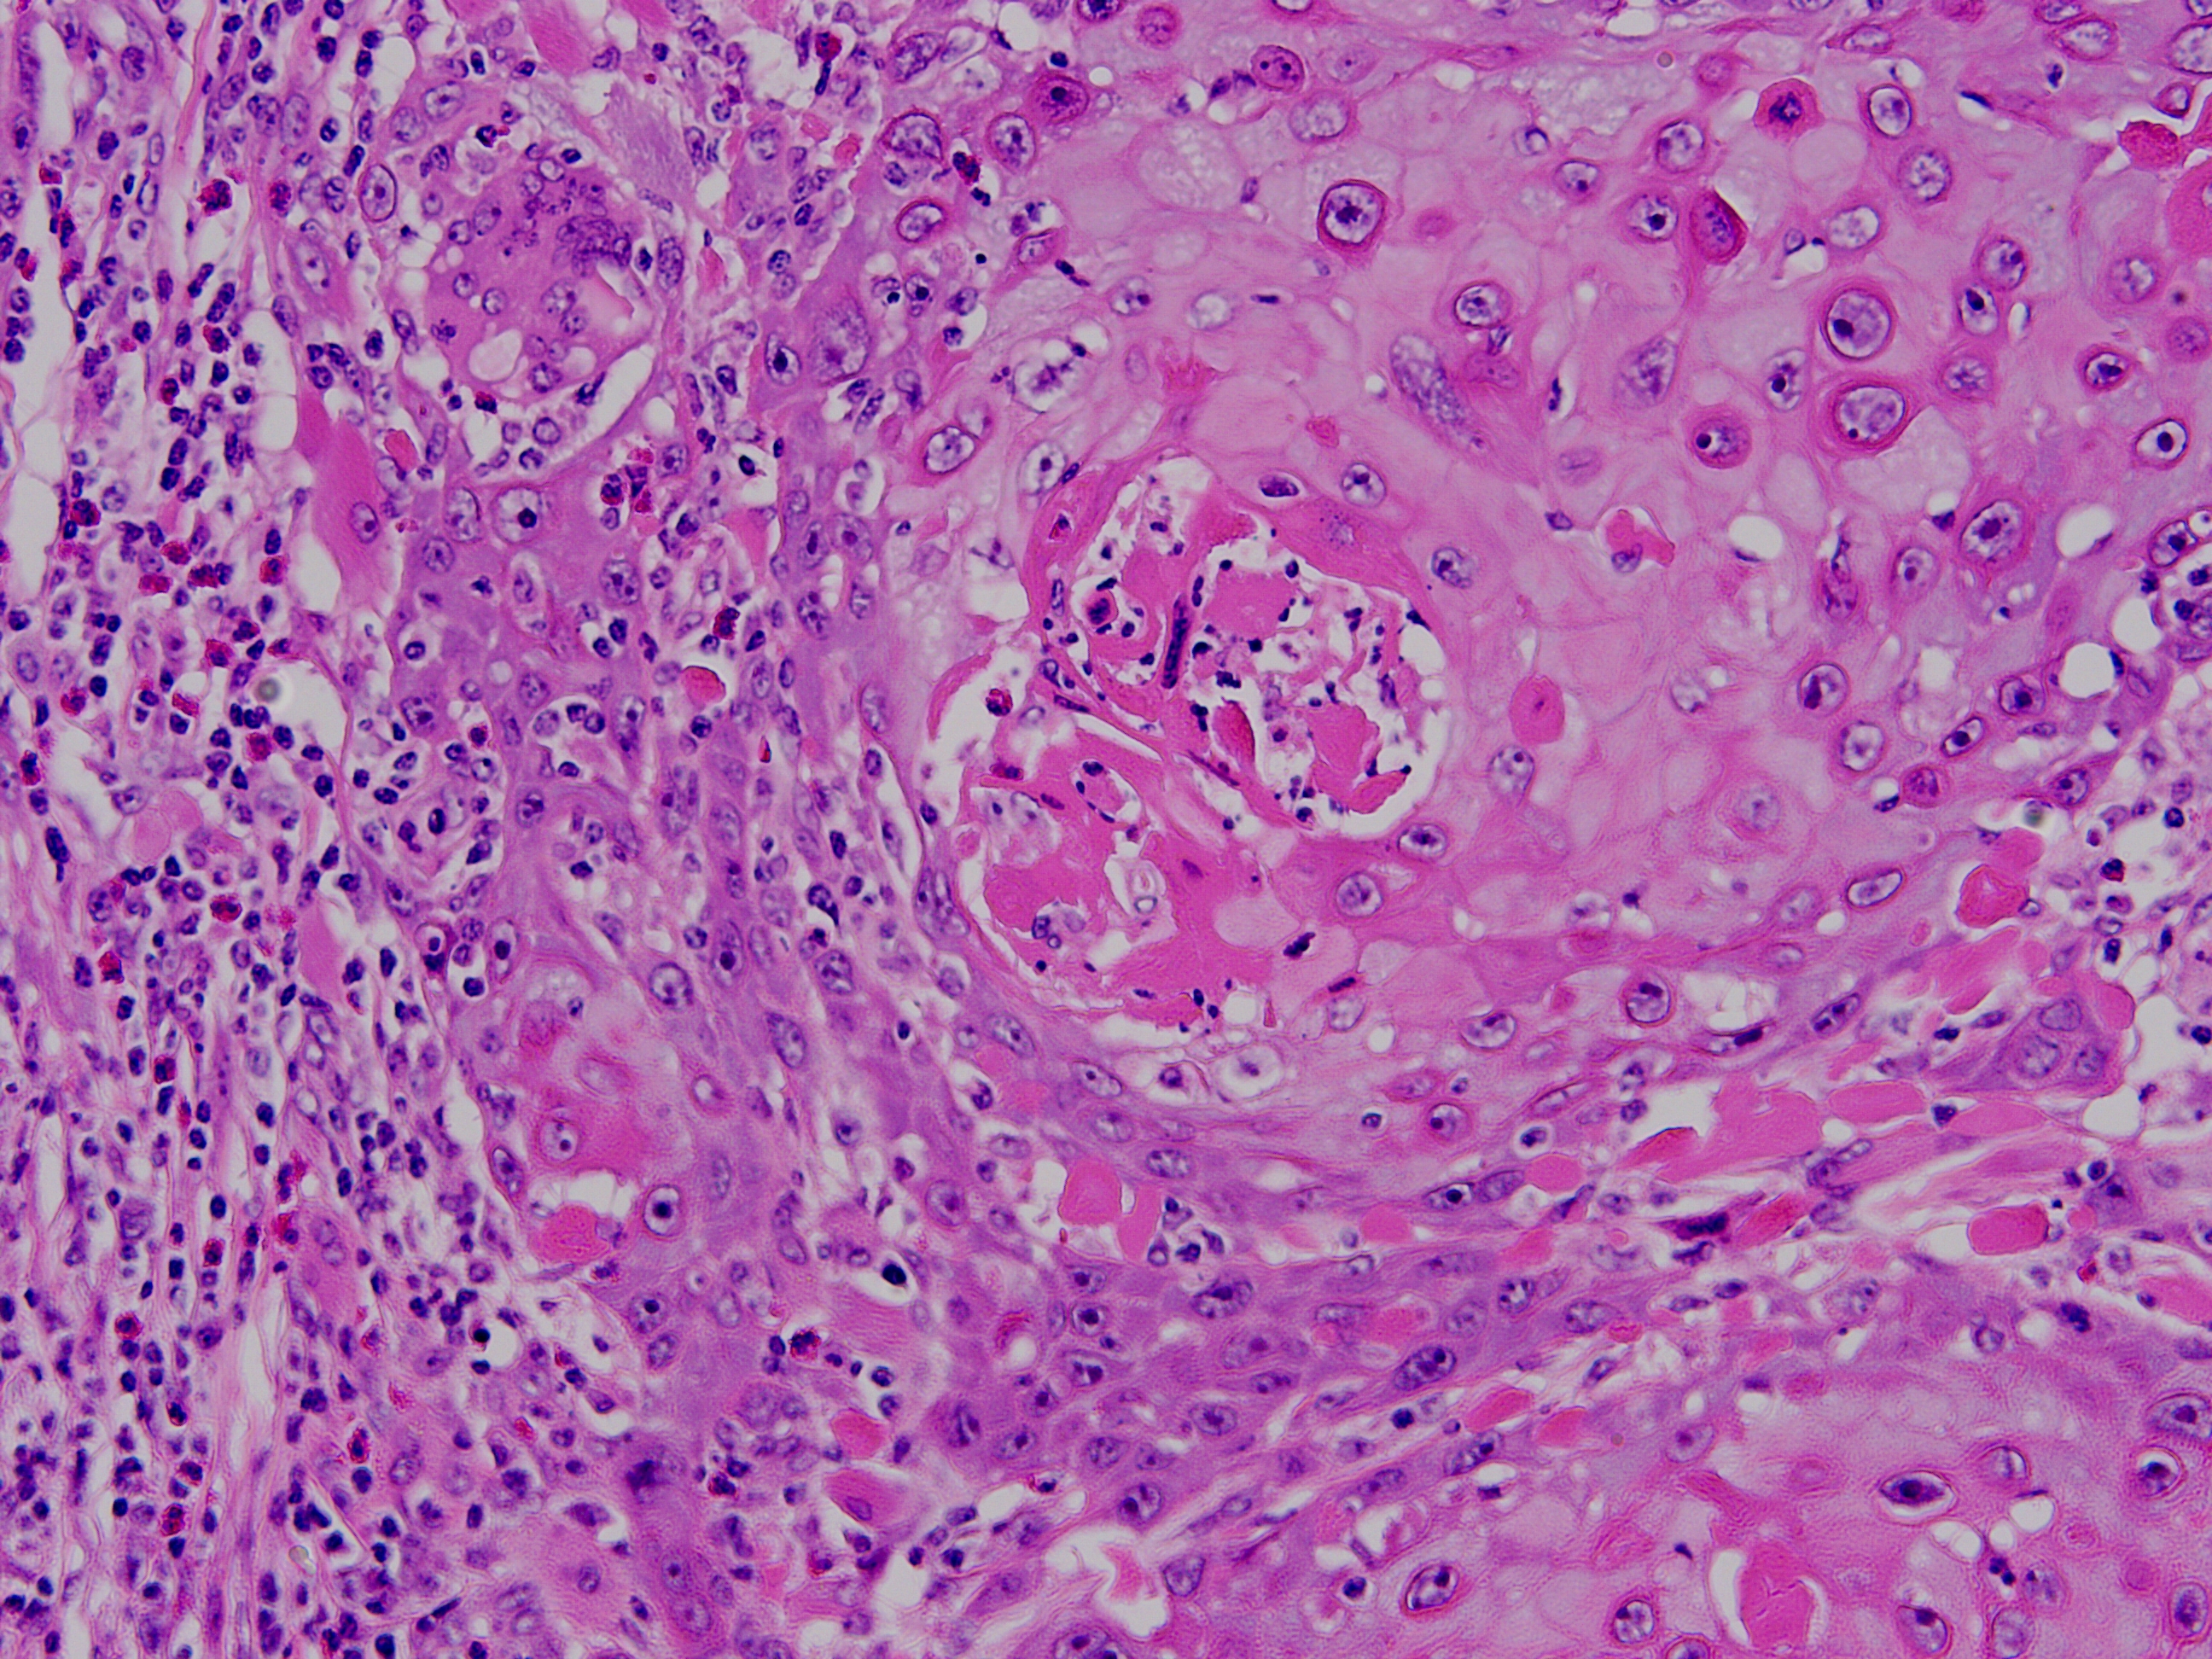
(H&E, 20x objective)
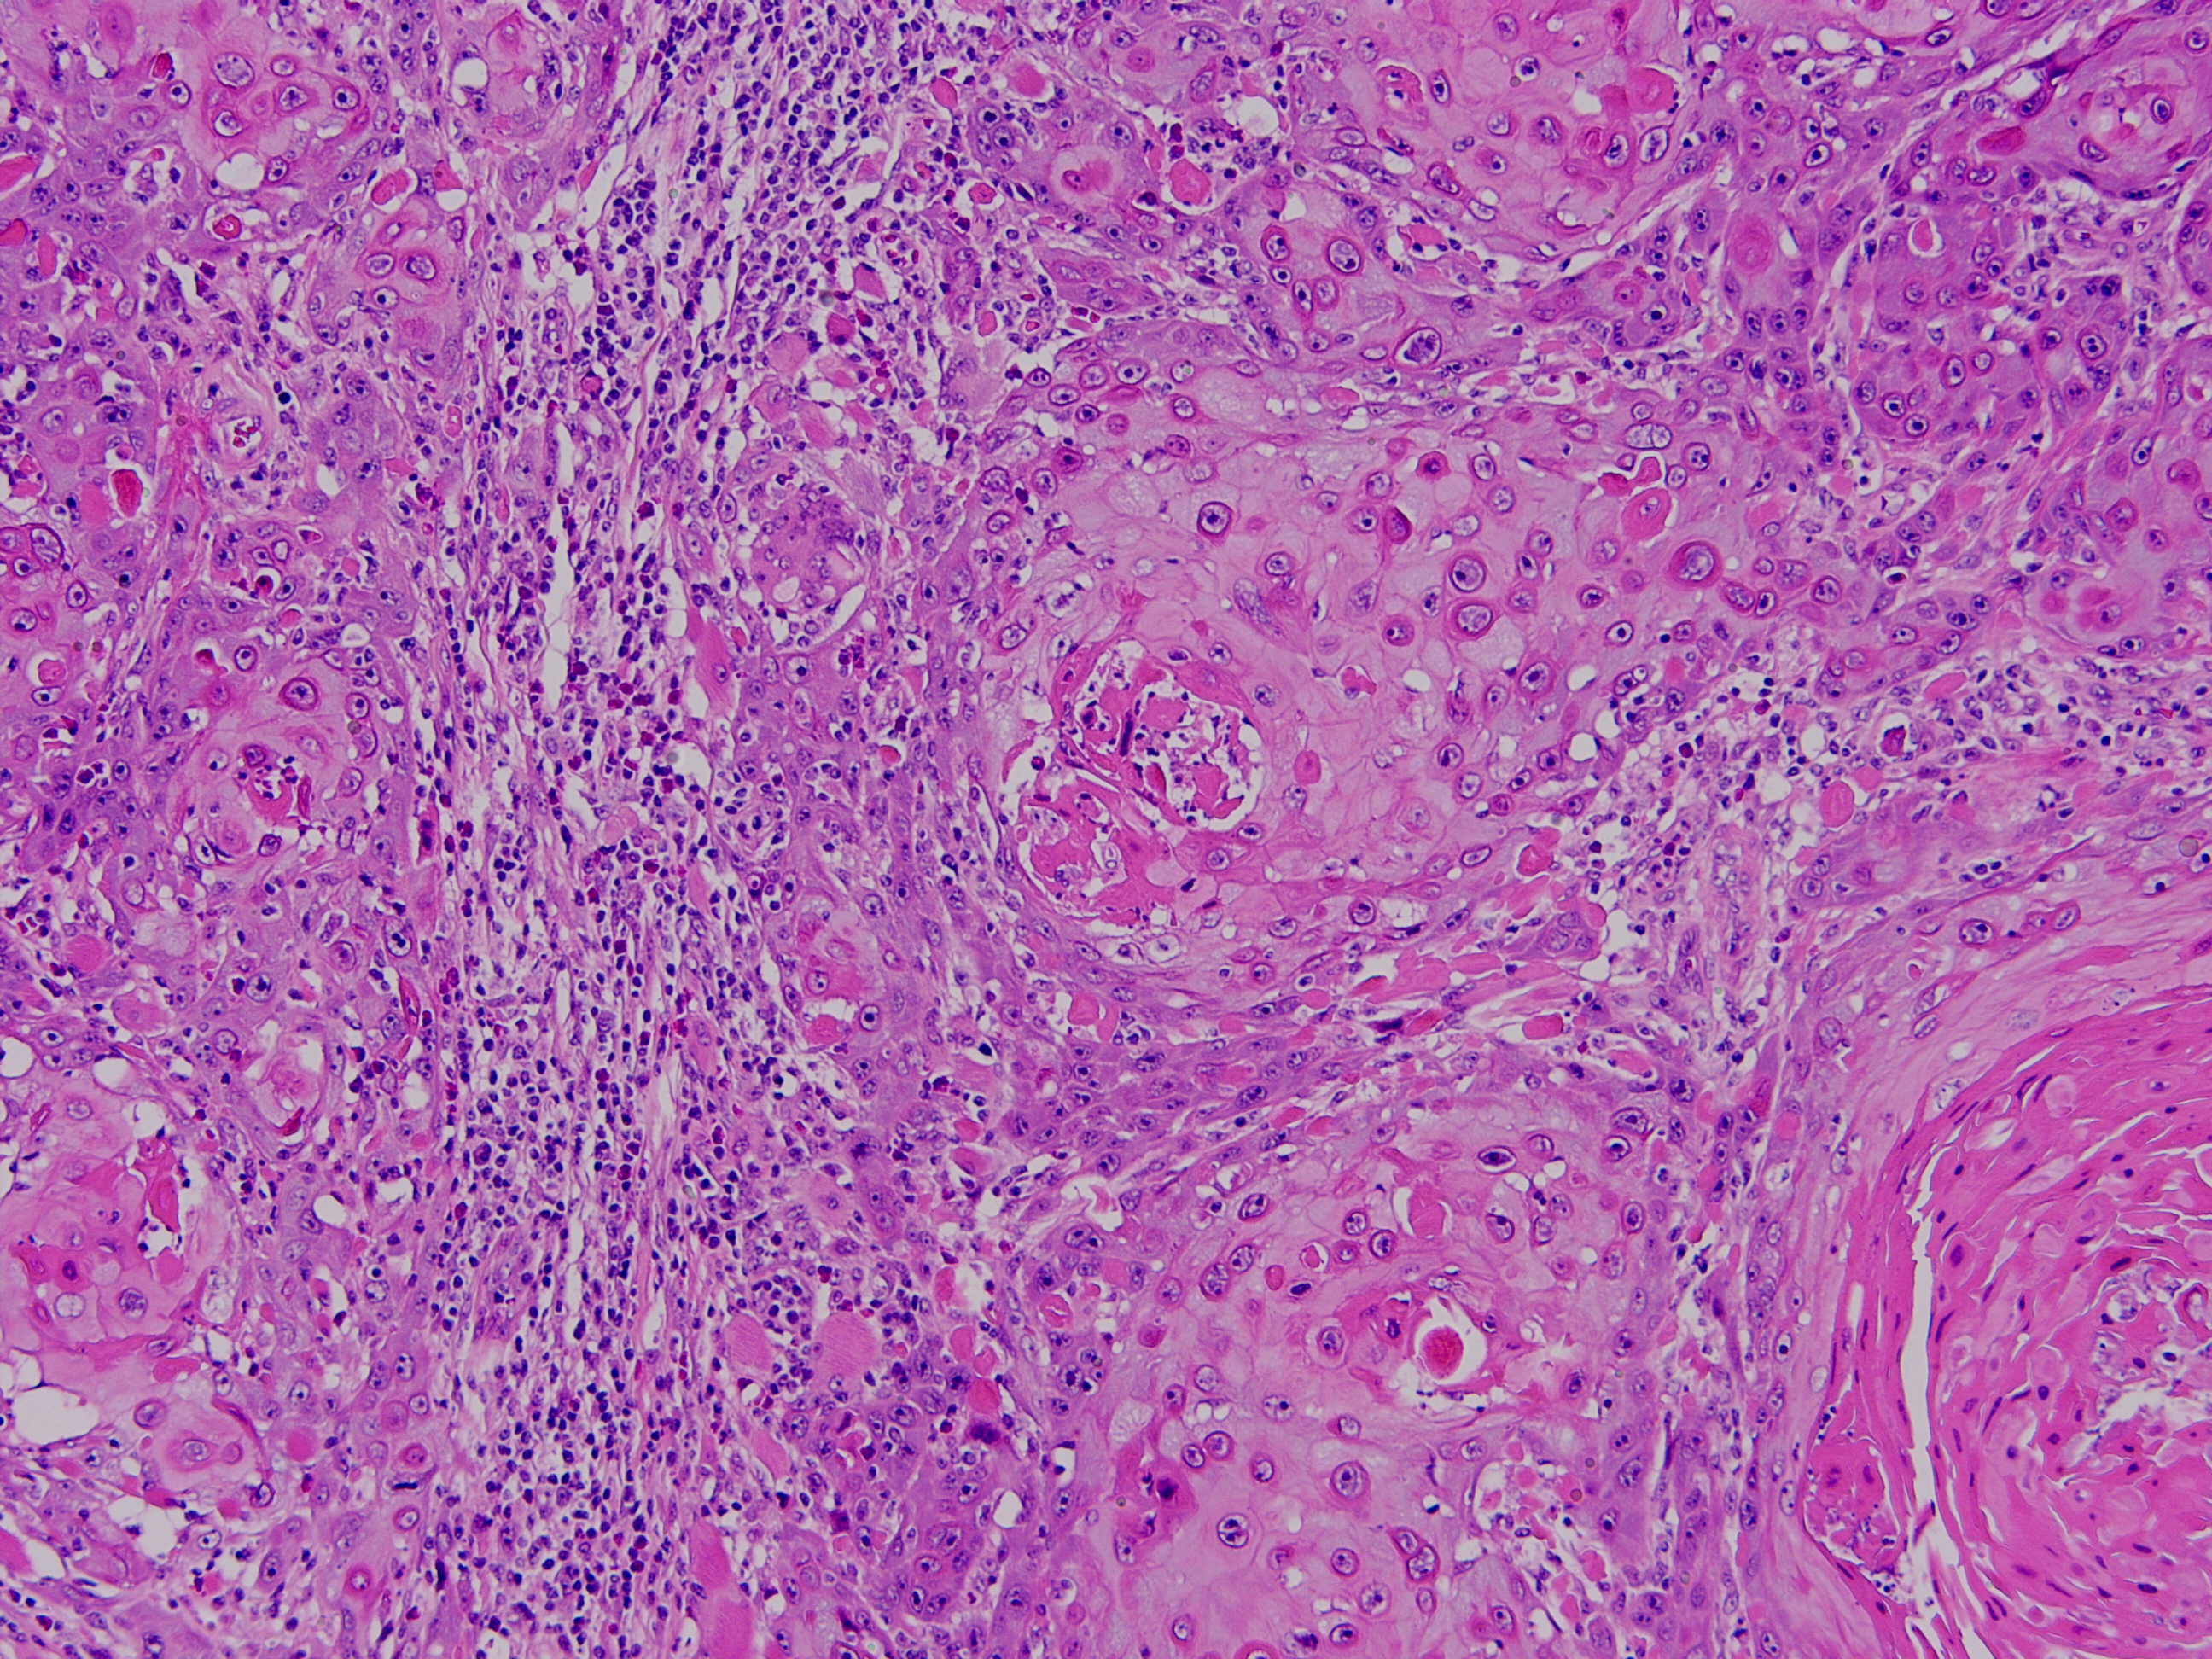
(H&E, 10x objective)
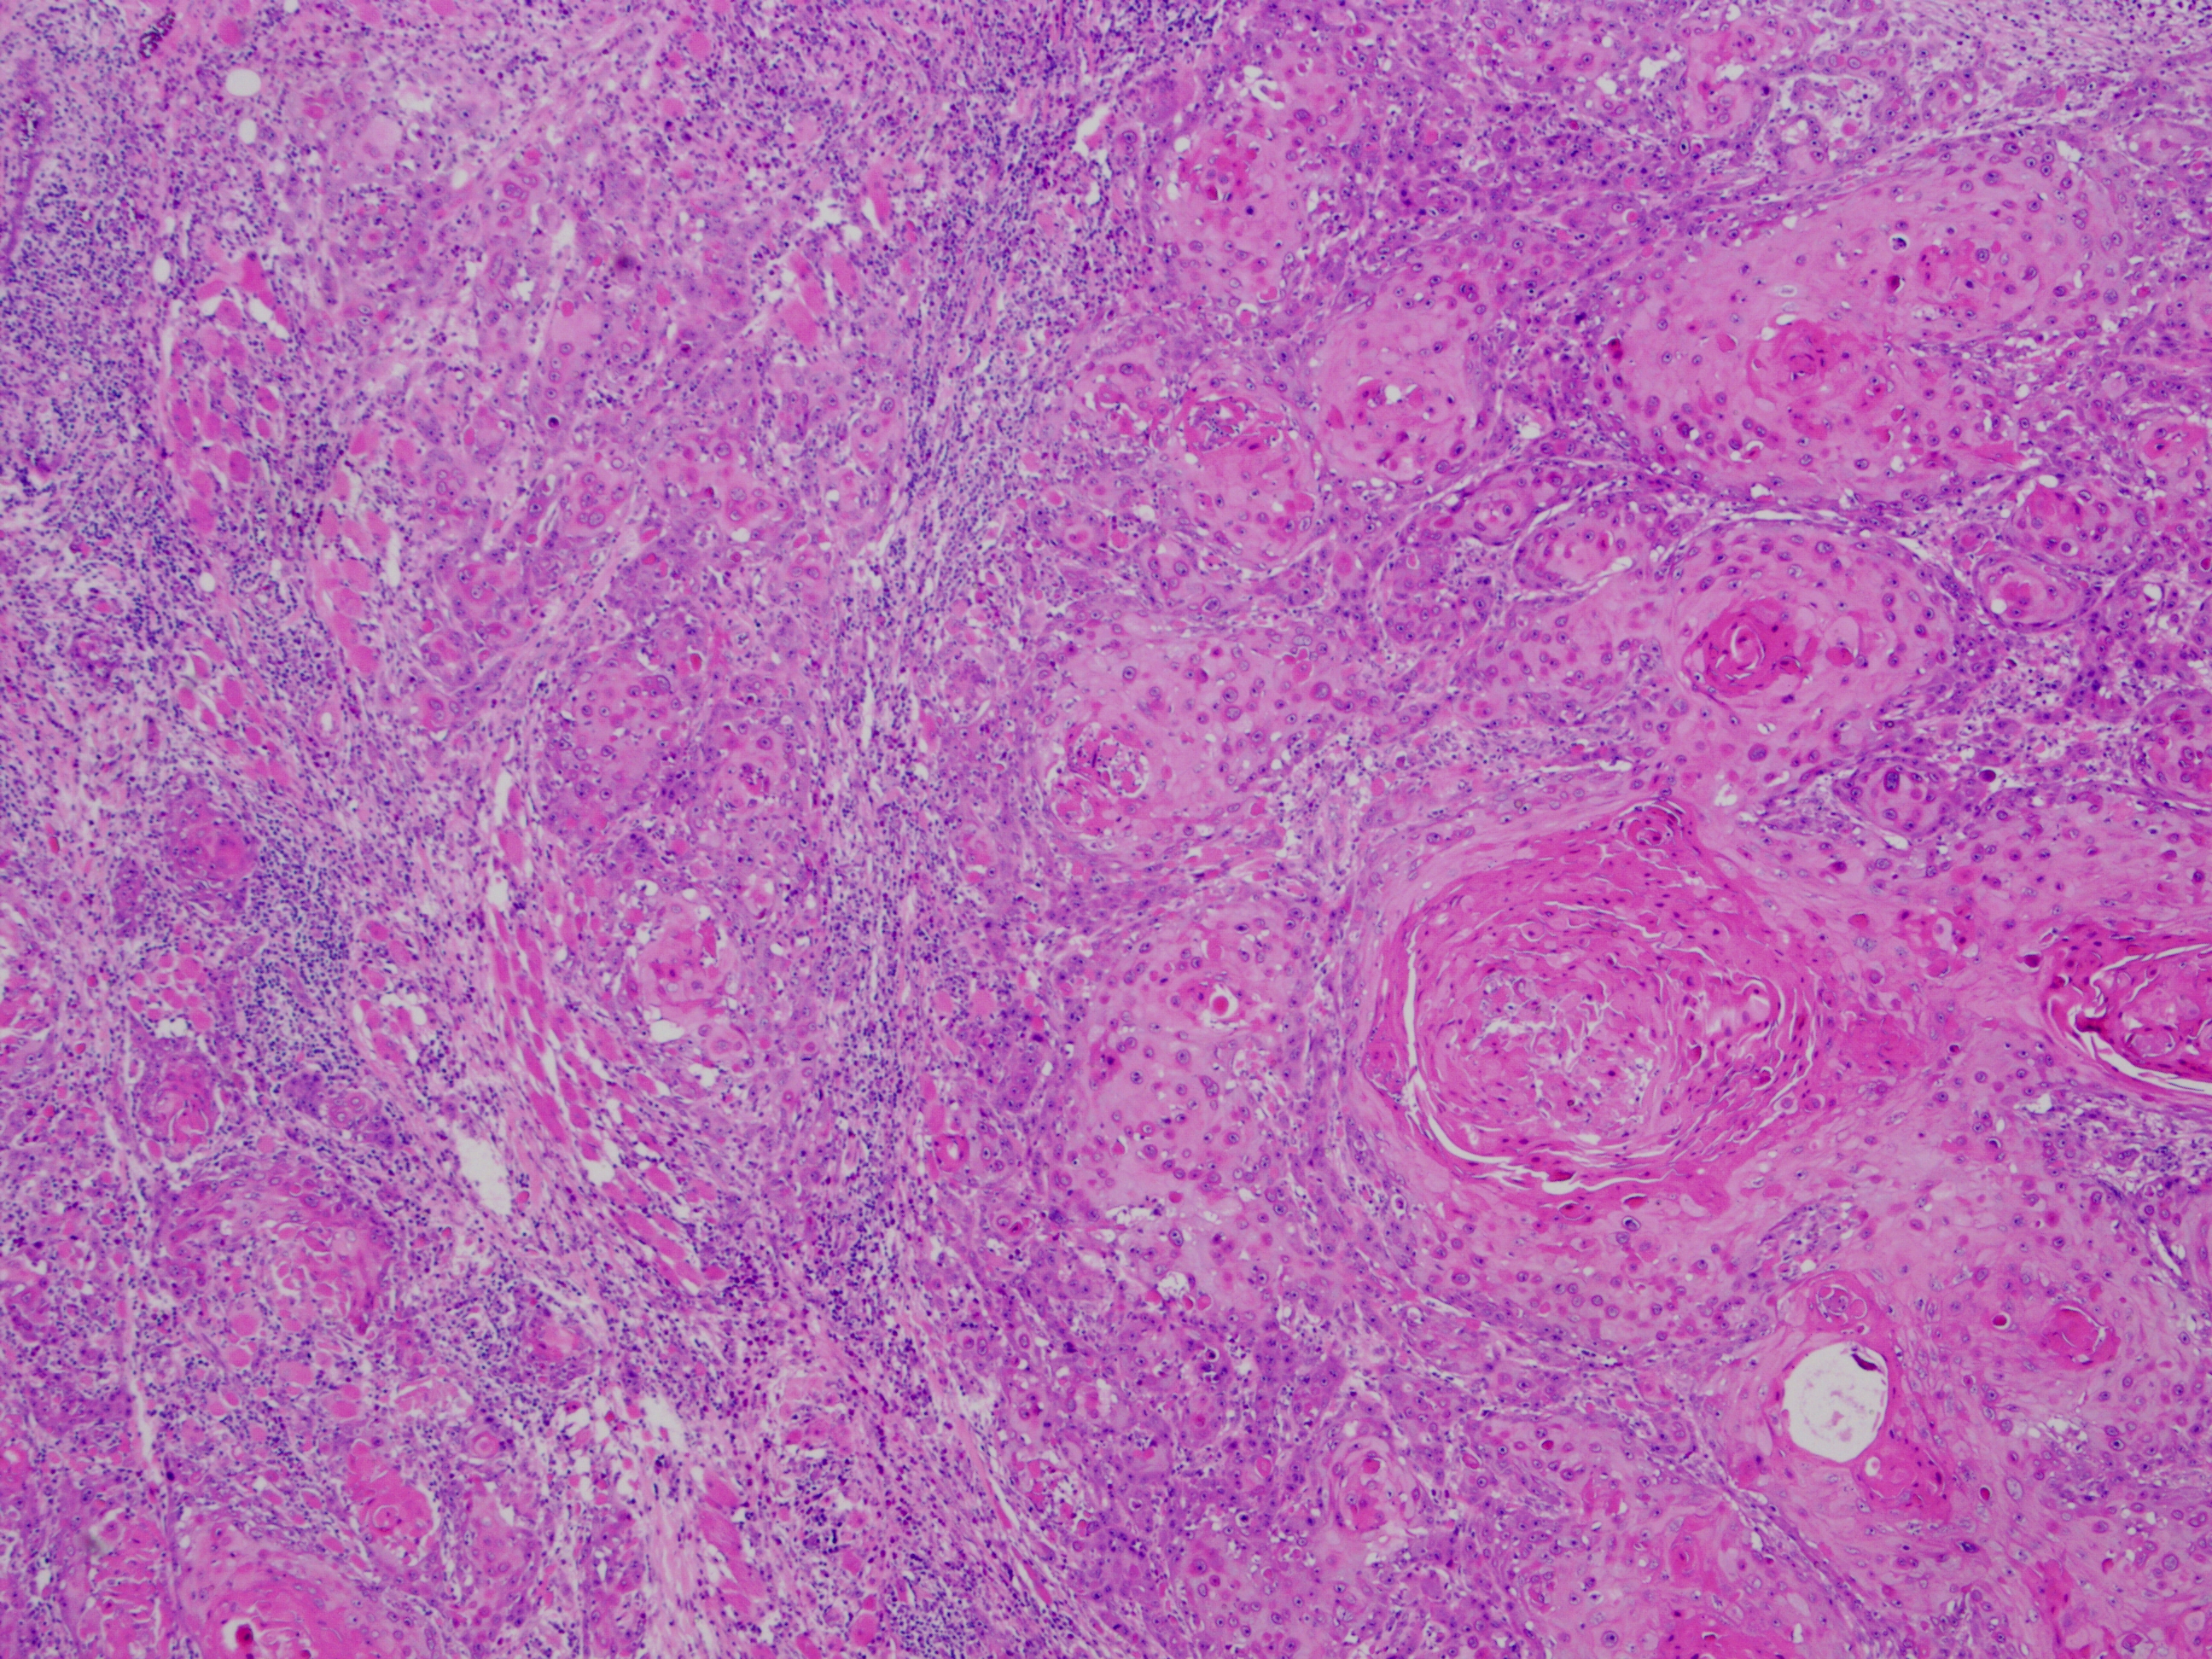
(H&E, 4x objective)
H&E-stained tissue from a patient who had surgery for a lesion of the inner cheek. The photos show the central part of the tumor.
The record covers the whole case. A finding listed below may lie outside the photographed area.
The diagnosis is squamous cell carcinoma, well differentiated. The record shows no perineural invasion (PNI), intravascular tumor emboli or lymph node metastasis. The surgical margin was clear of tumor.